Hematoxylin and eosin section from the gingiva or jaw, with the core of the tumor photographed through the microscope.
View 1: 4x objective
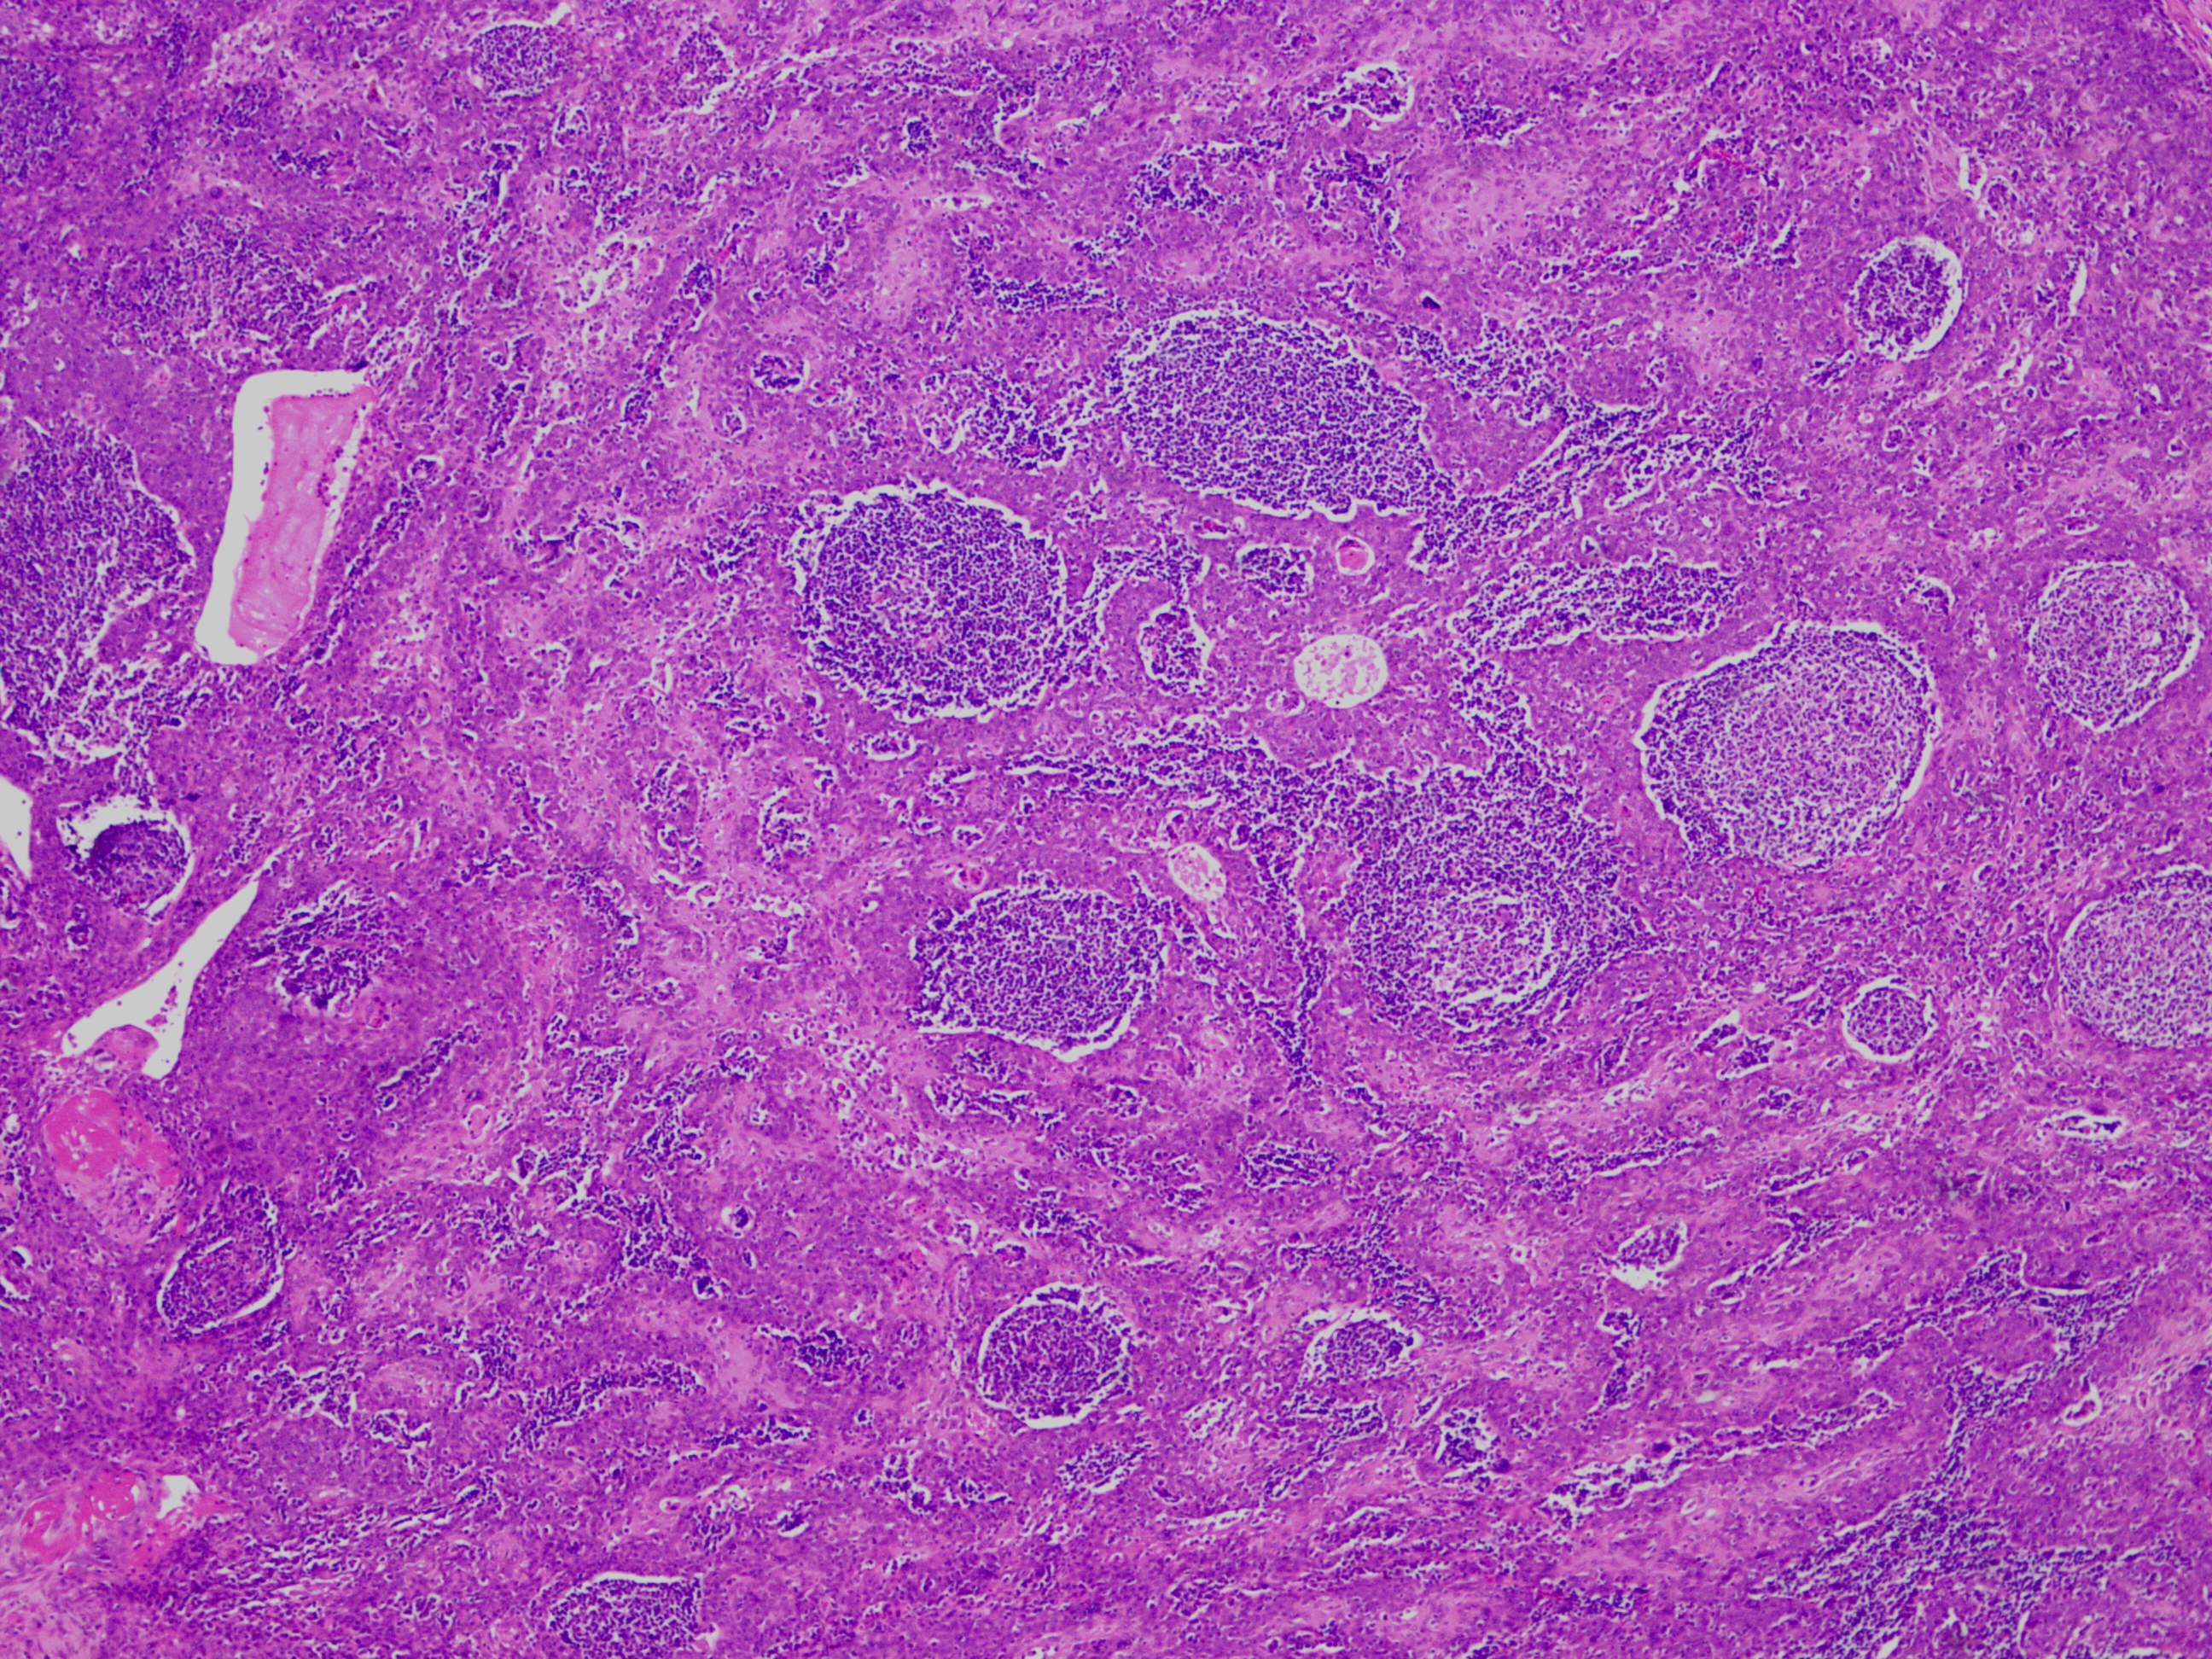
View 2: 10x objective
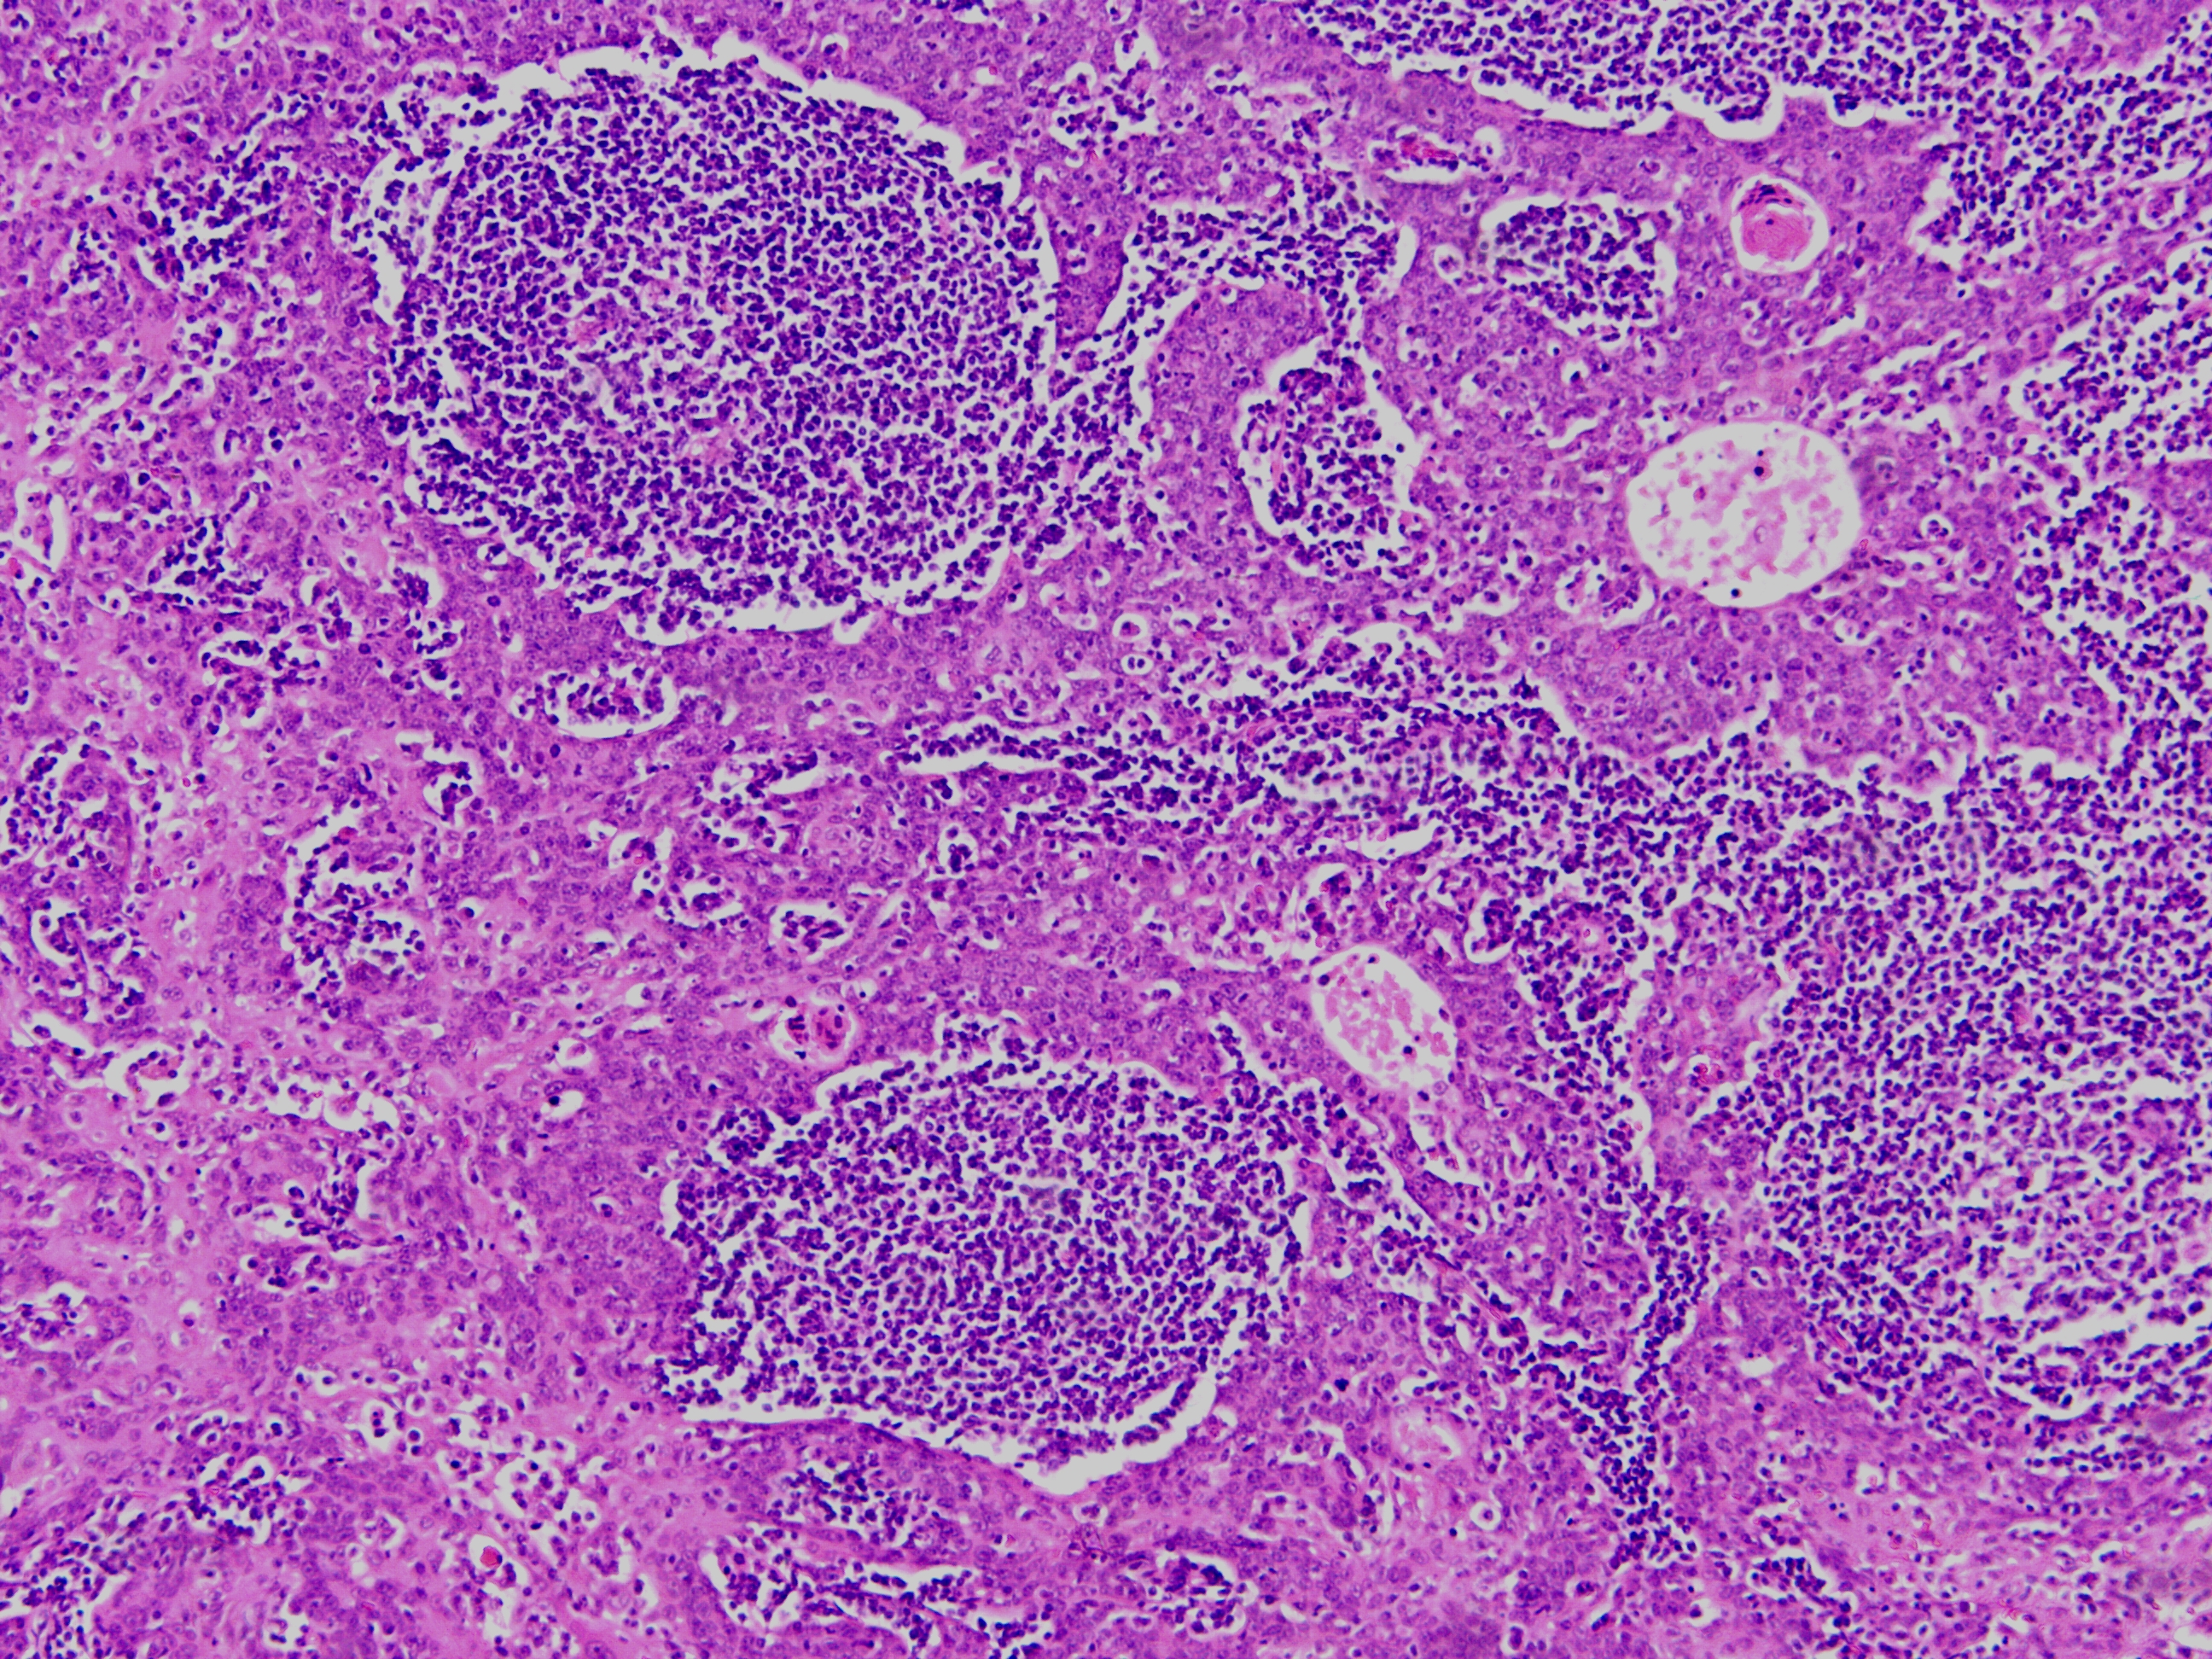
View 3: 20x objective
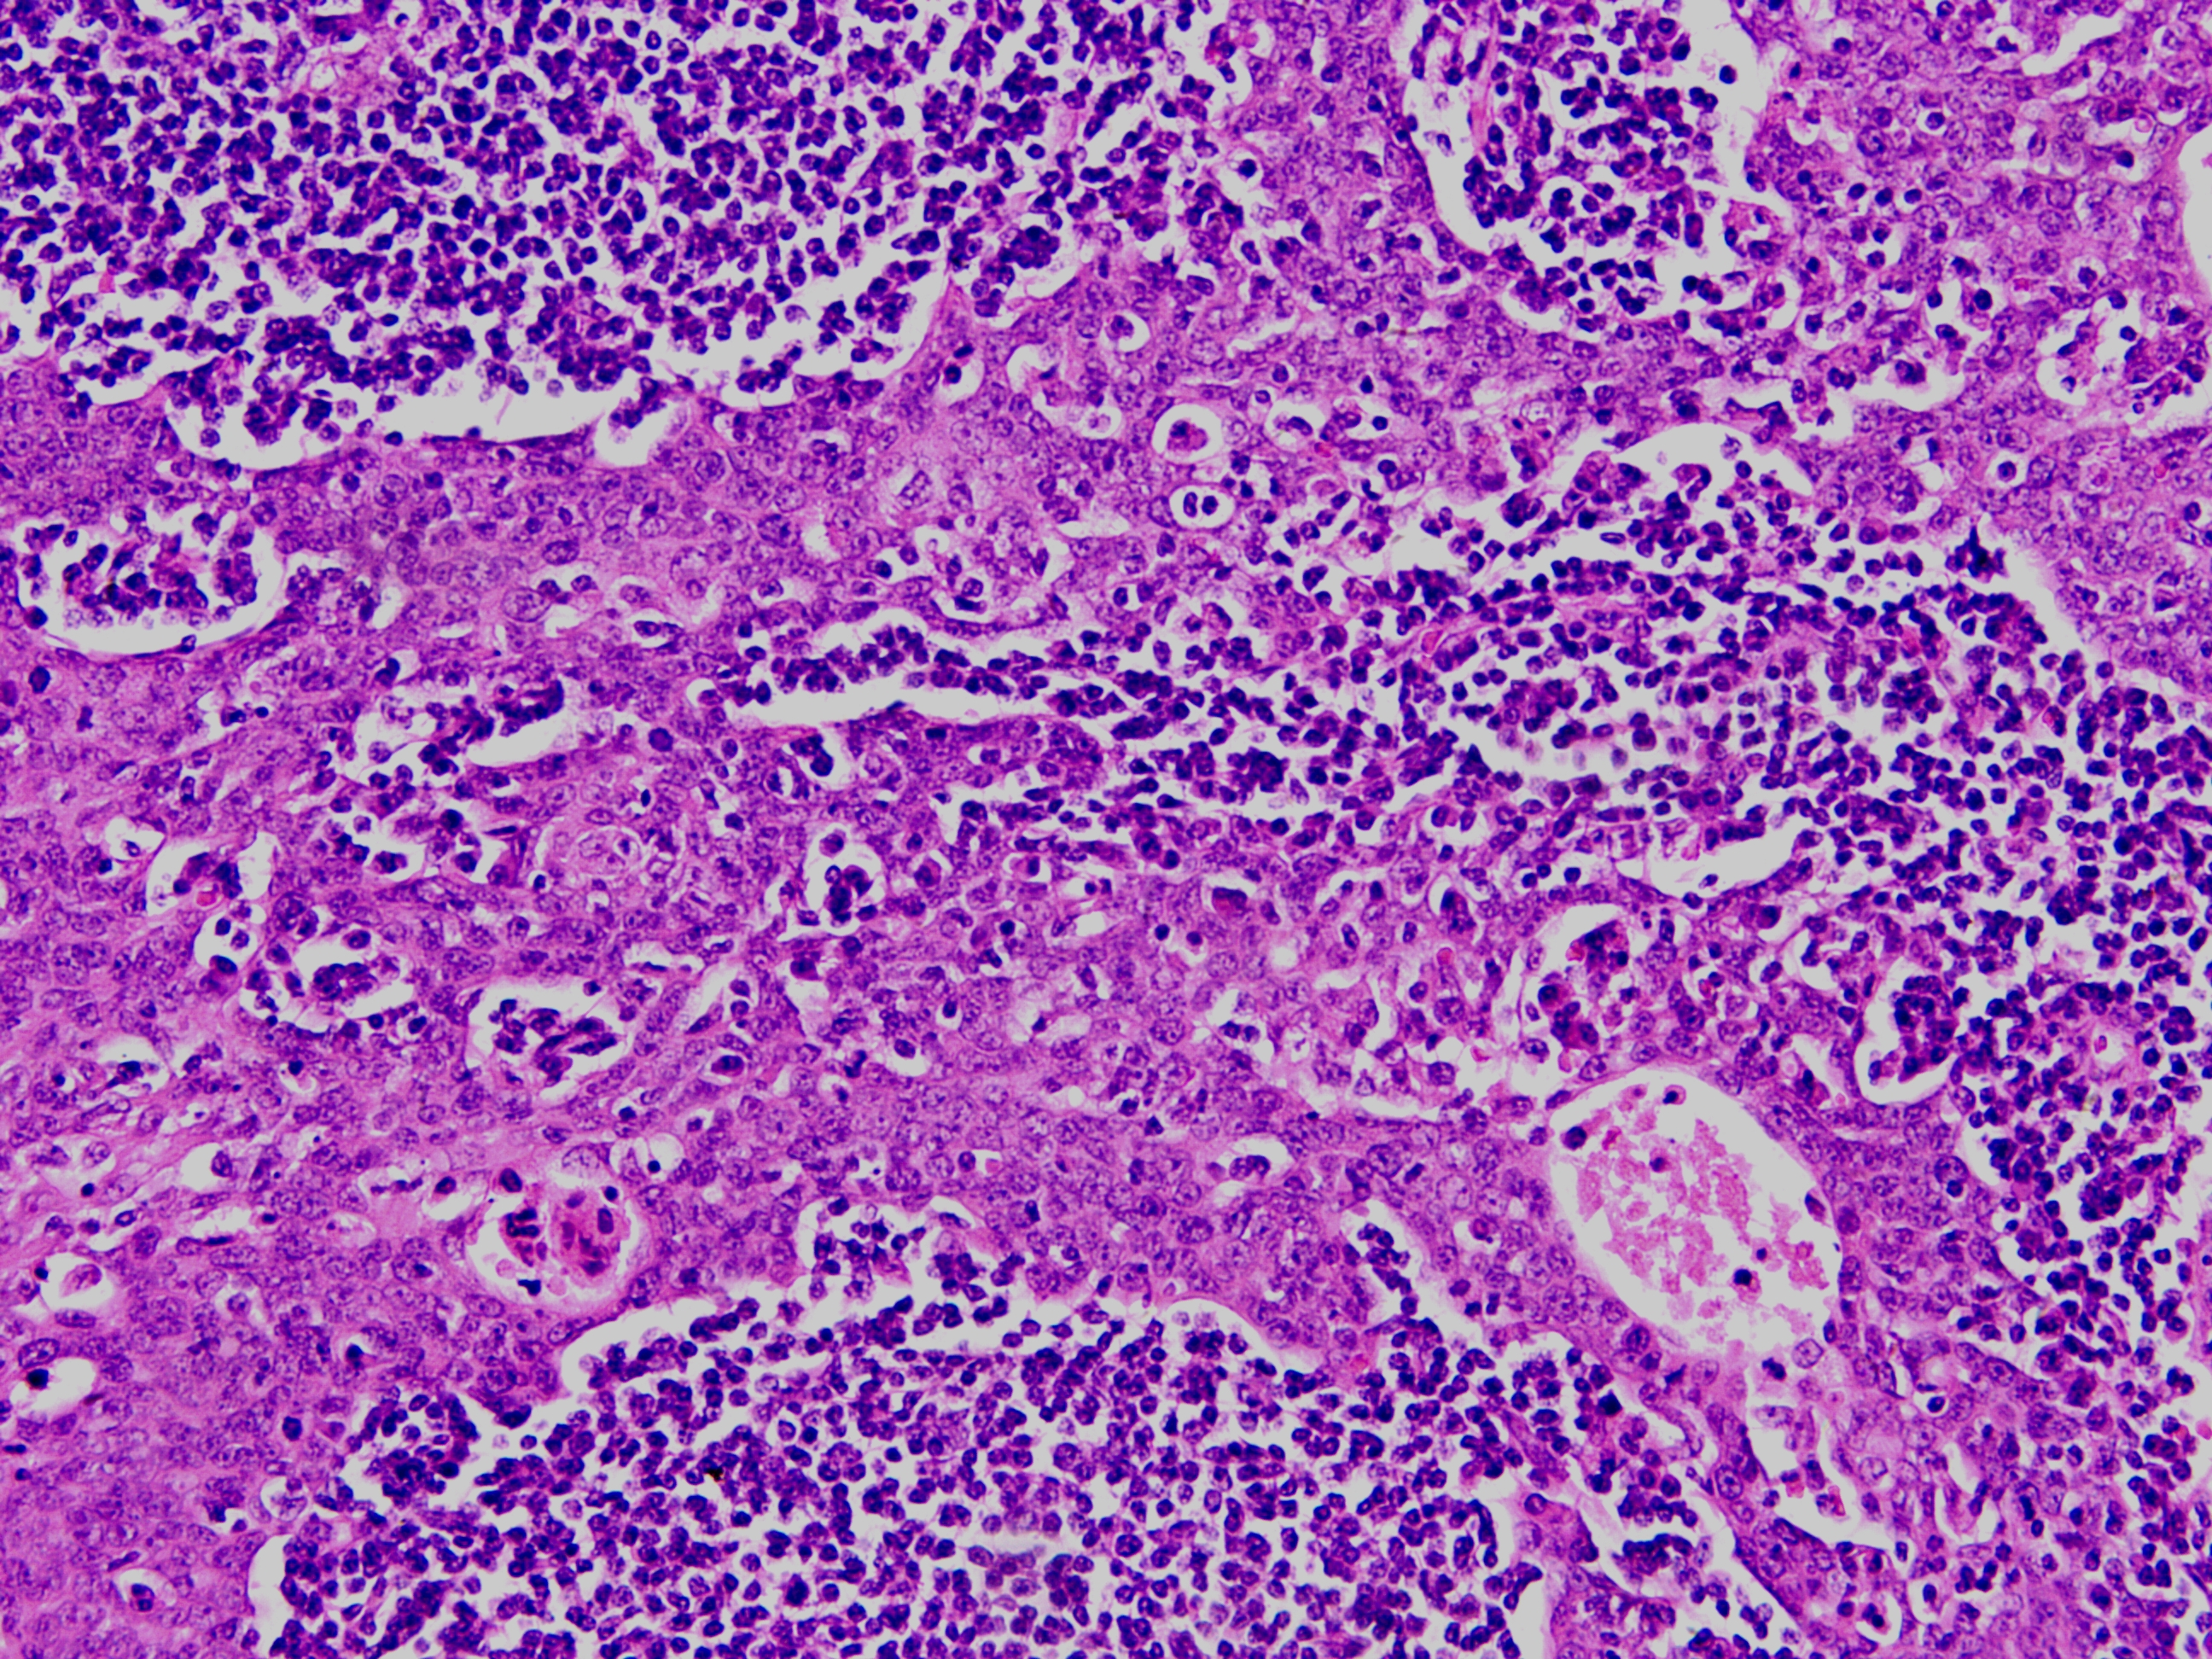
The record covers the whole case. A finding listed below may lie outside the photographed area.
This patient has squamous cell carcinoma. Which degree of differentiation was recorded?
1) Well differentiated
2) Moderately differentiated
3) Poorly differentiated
Answer: 3) Poorly differentiated.
The record also documents metastasis to head and neck lymph nodes. There is no record of perineural invasion (PNI) or vascular invasion. The record gives the resection margin as clear of tumor.